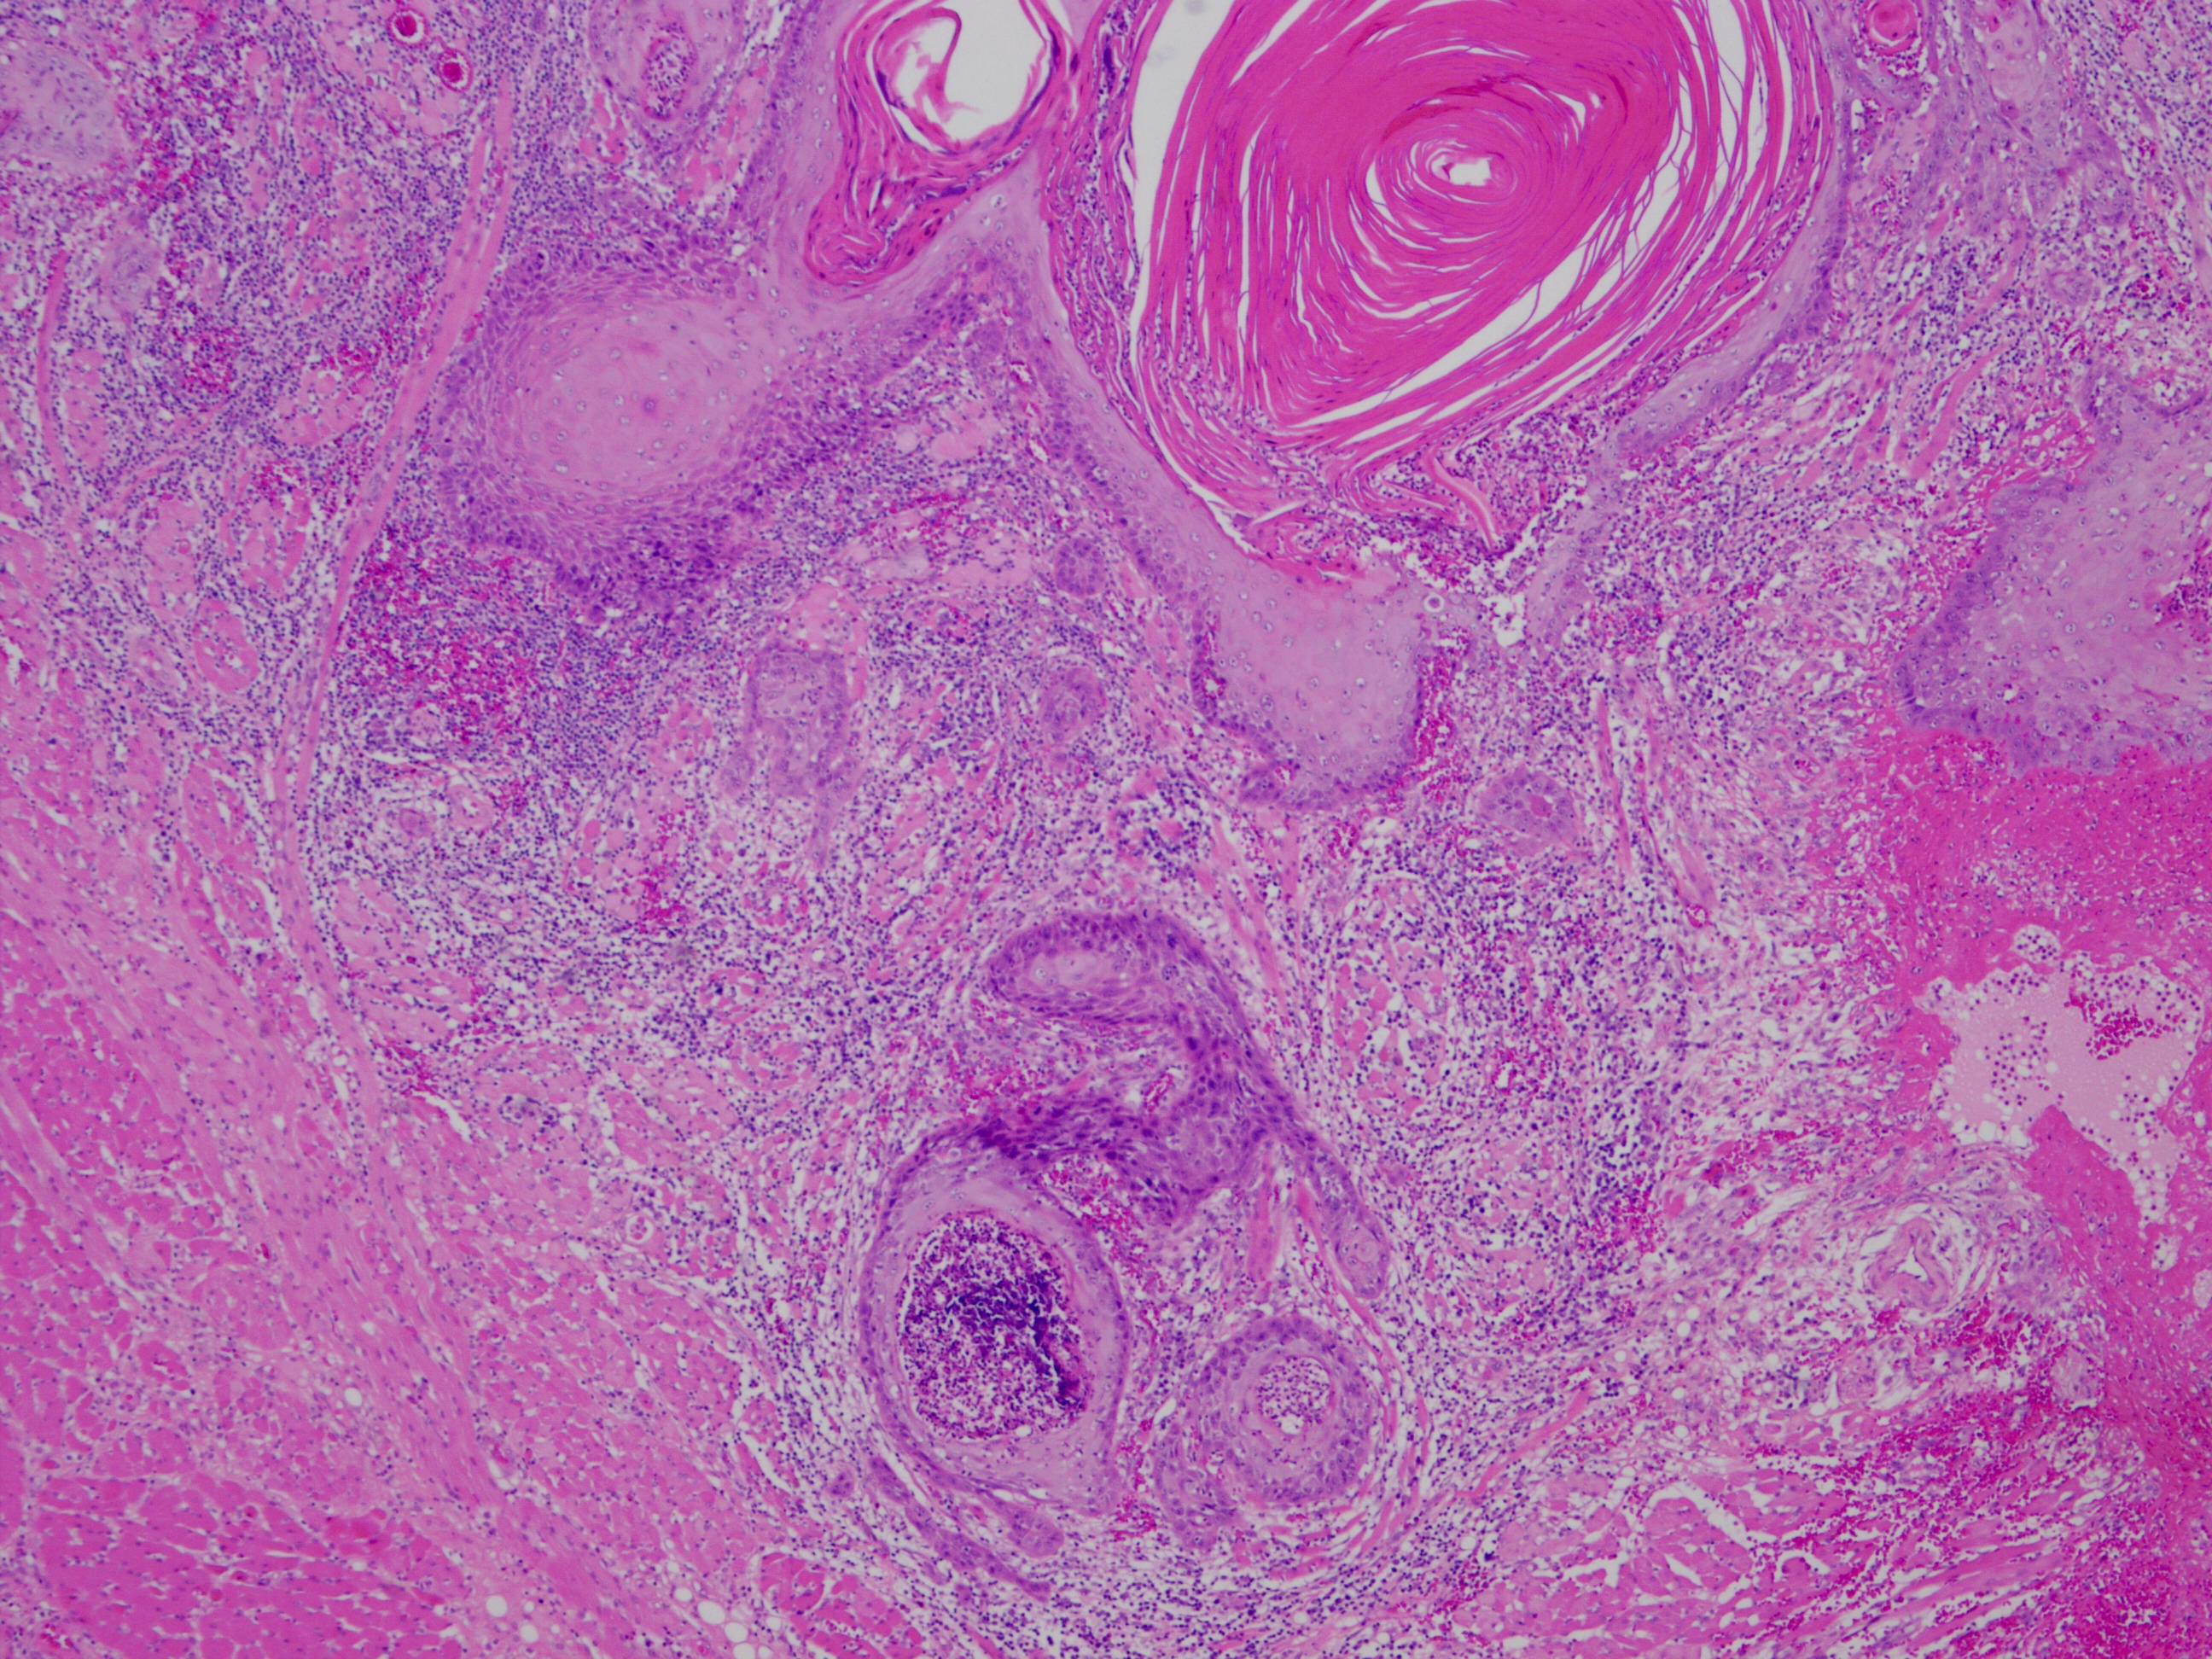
(H&E, original magnification x40)
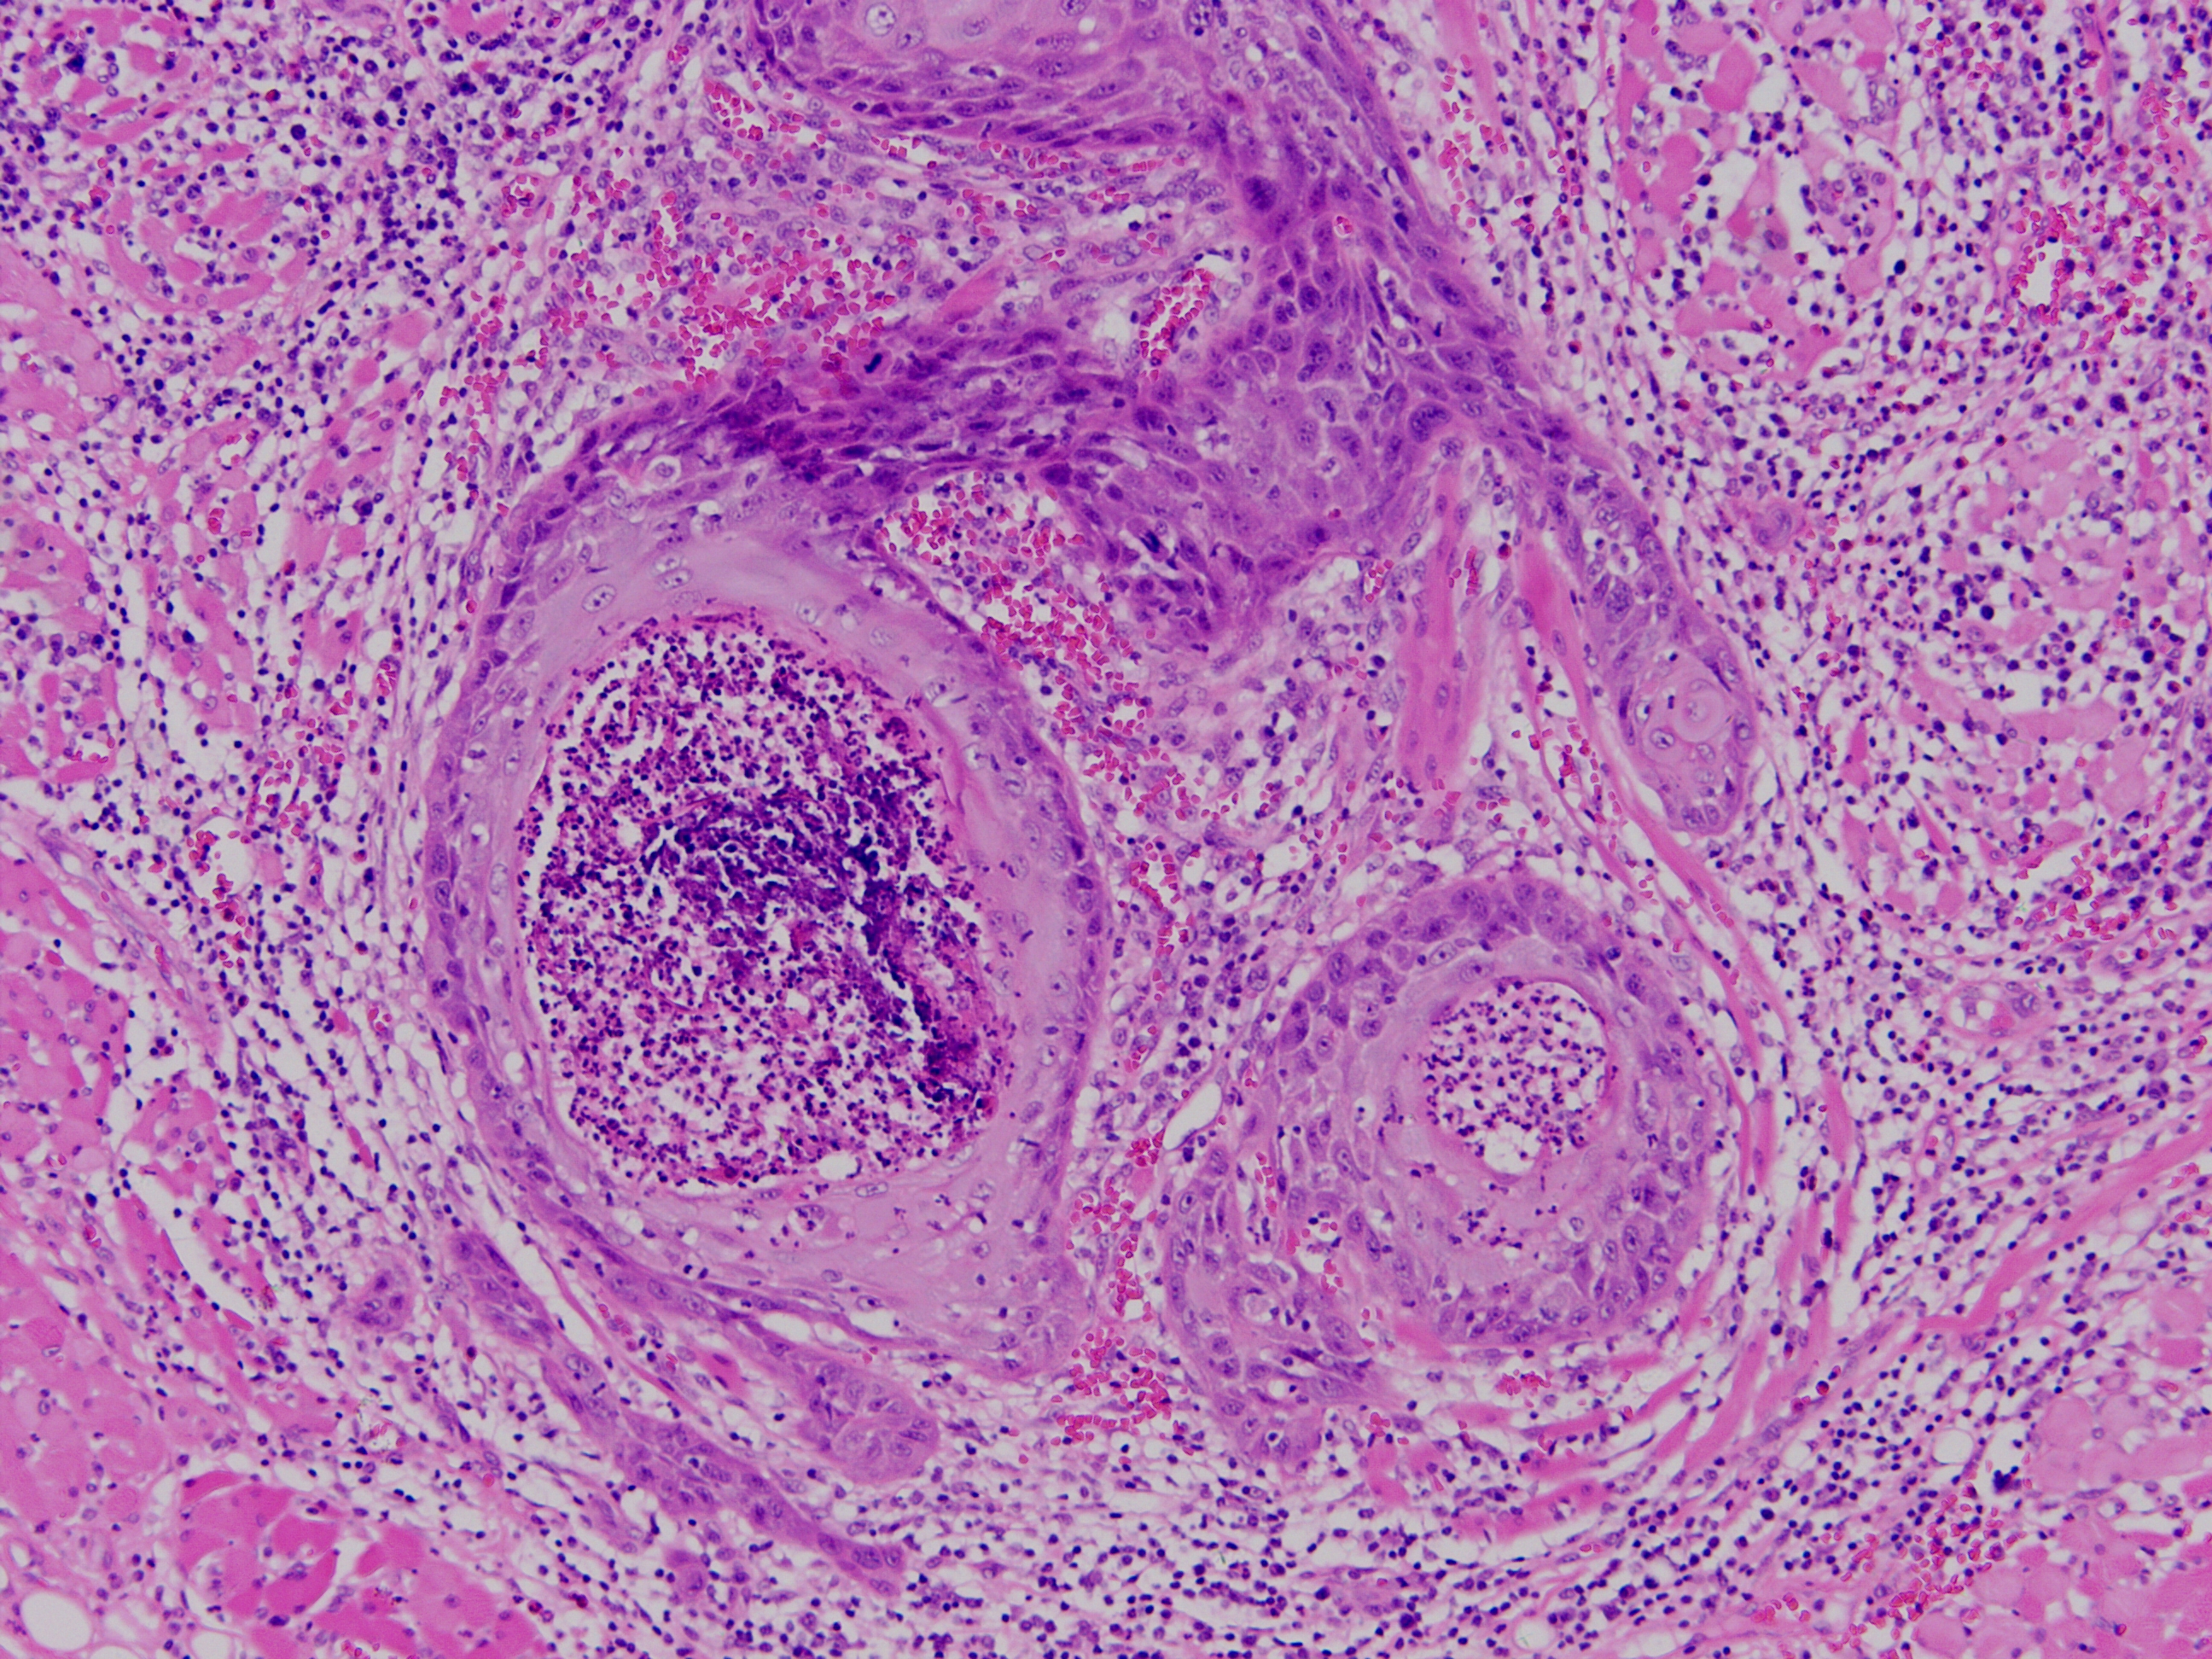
(H&E, original magnification x100)
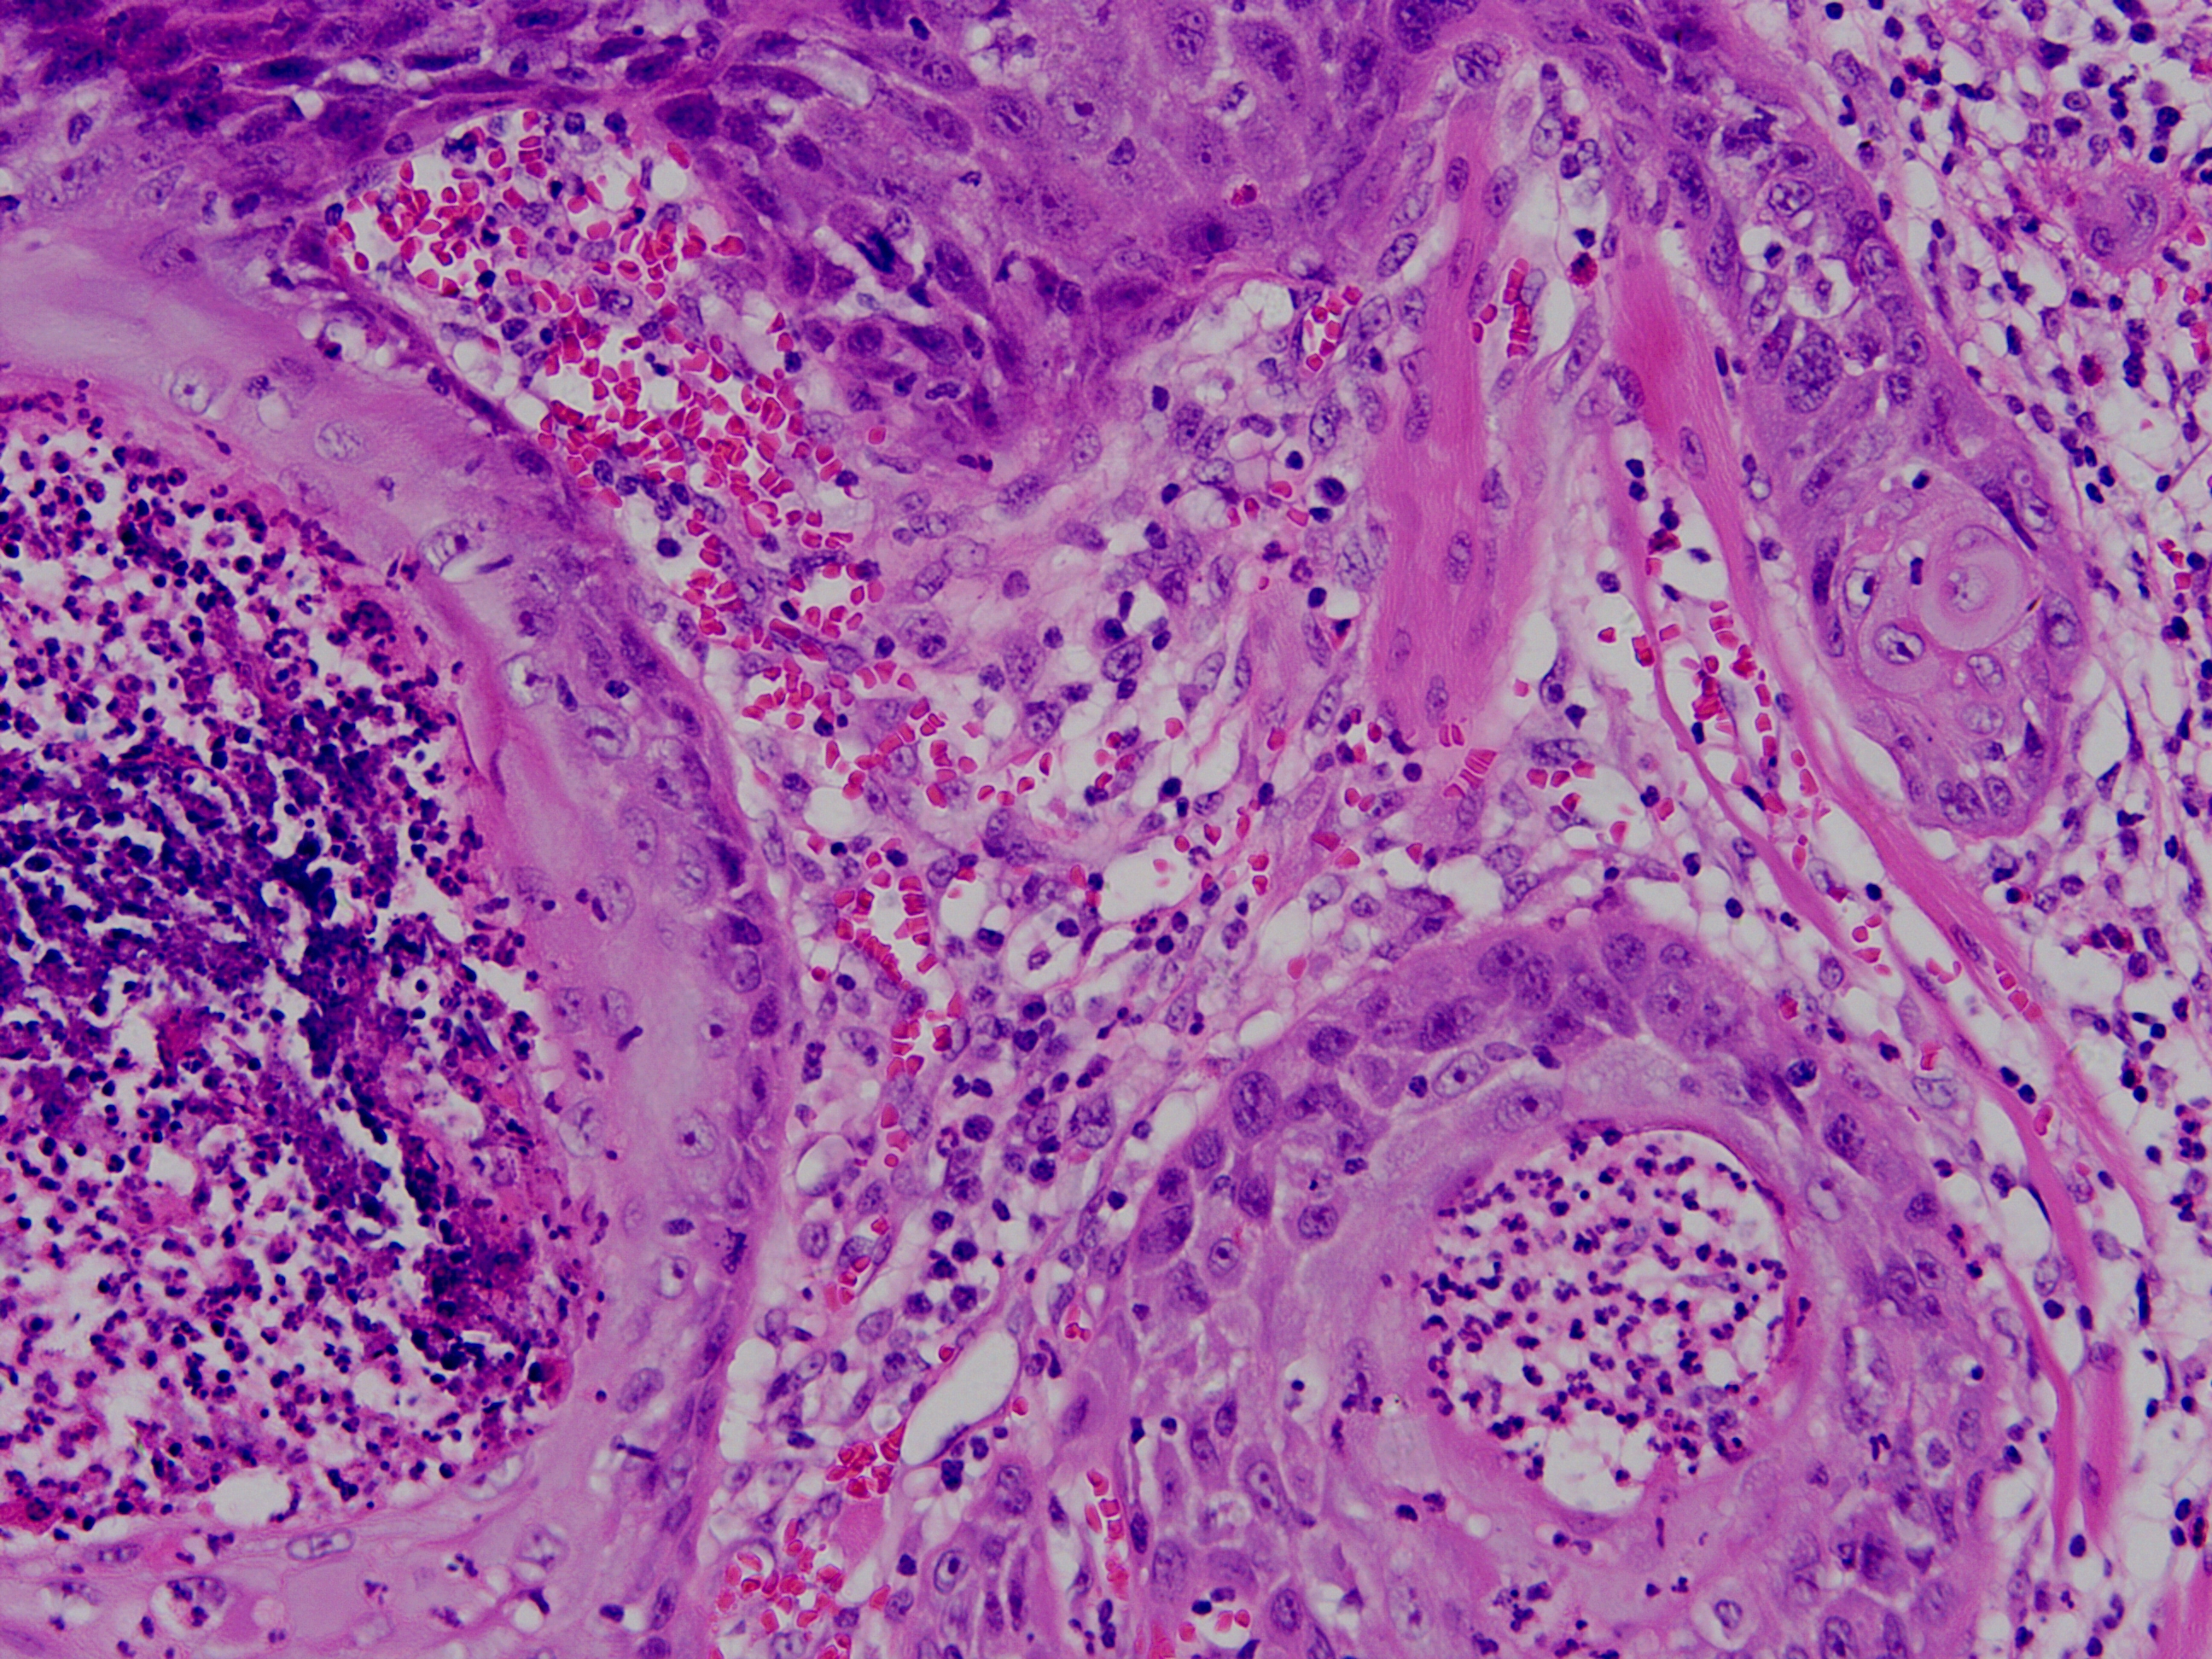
(H&E, original magnification x200)
H&E section from the tongue showing the center of the lesion.
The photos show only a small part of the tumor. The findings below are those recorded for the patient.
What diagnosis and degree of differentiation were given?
Squamous cell carcinoma, well differentiated.
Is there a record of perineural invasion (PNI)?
No.
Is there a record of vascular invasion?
No.
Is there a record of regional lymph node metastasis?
No, none was recorded.
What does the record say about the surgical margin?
Clear of tumor.